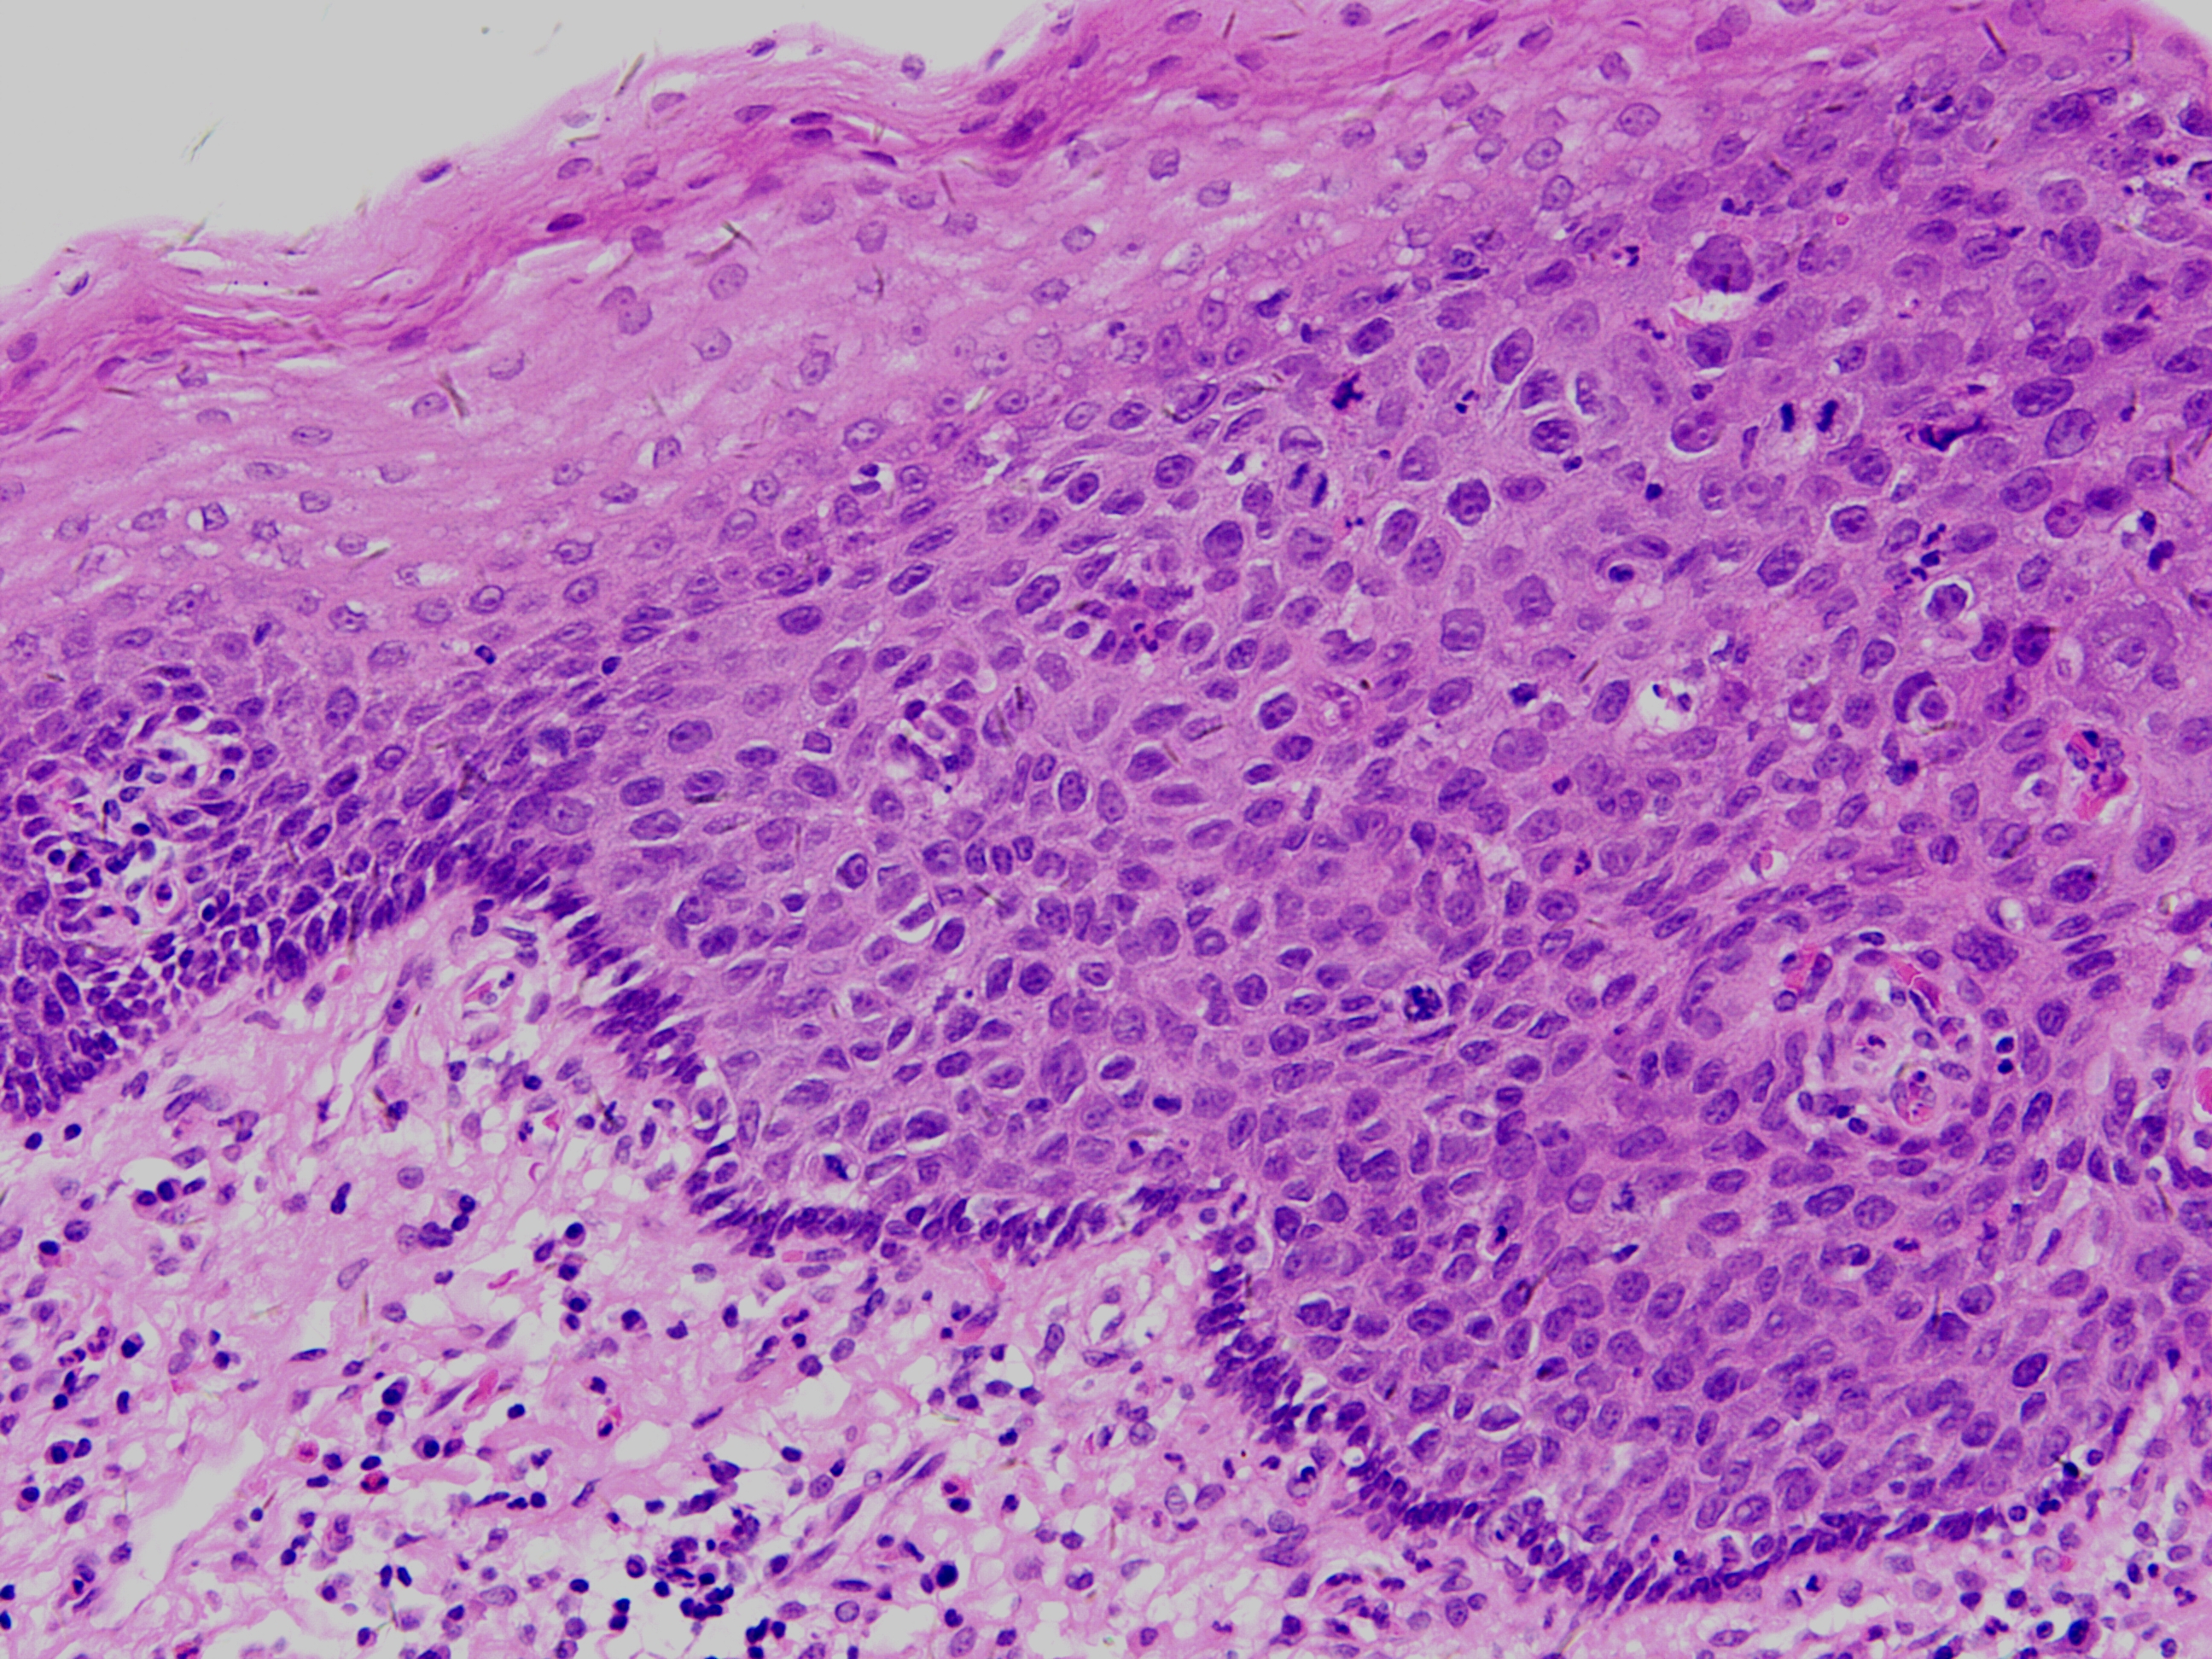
Above: 20× objective.
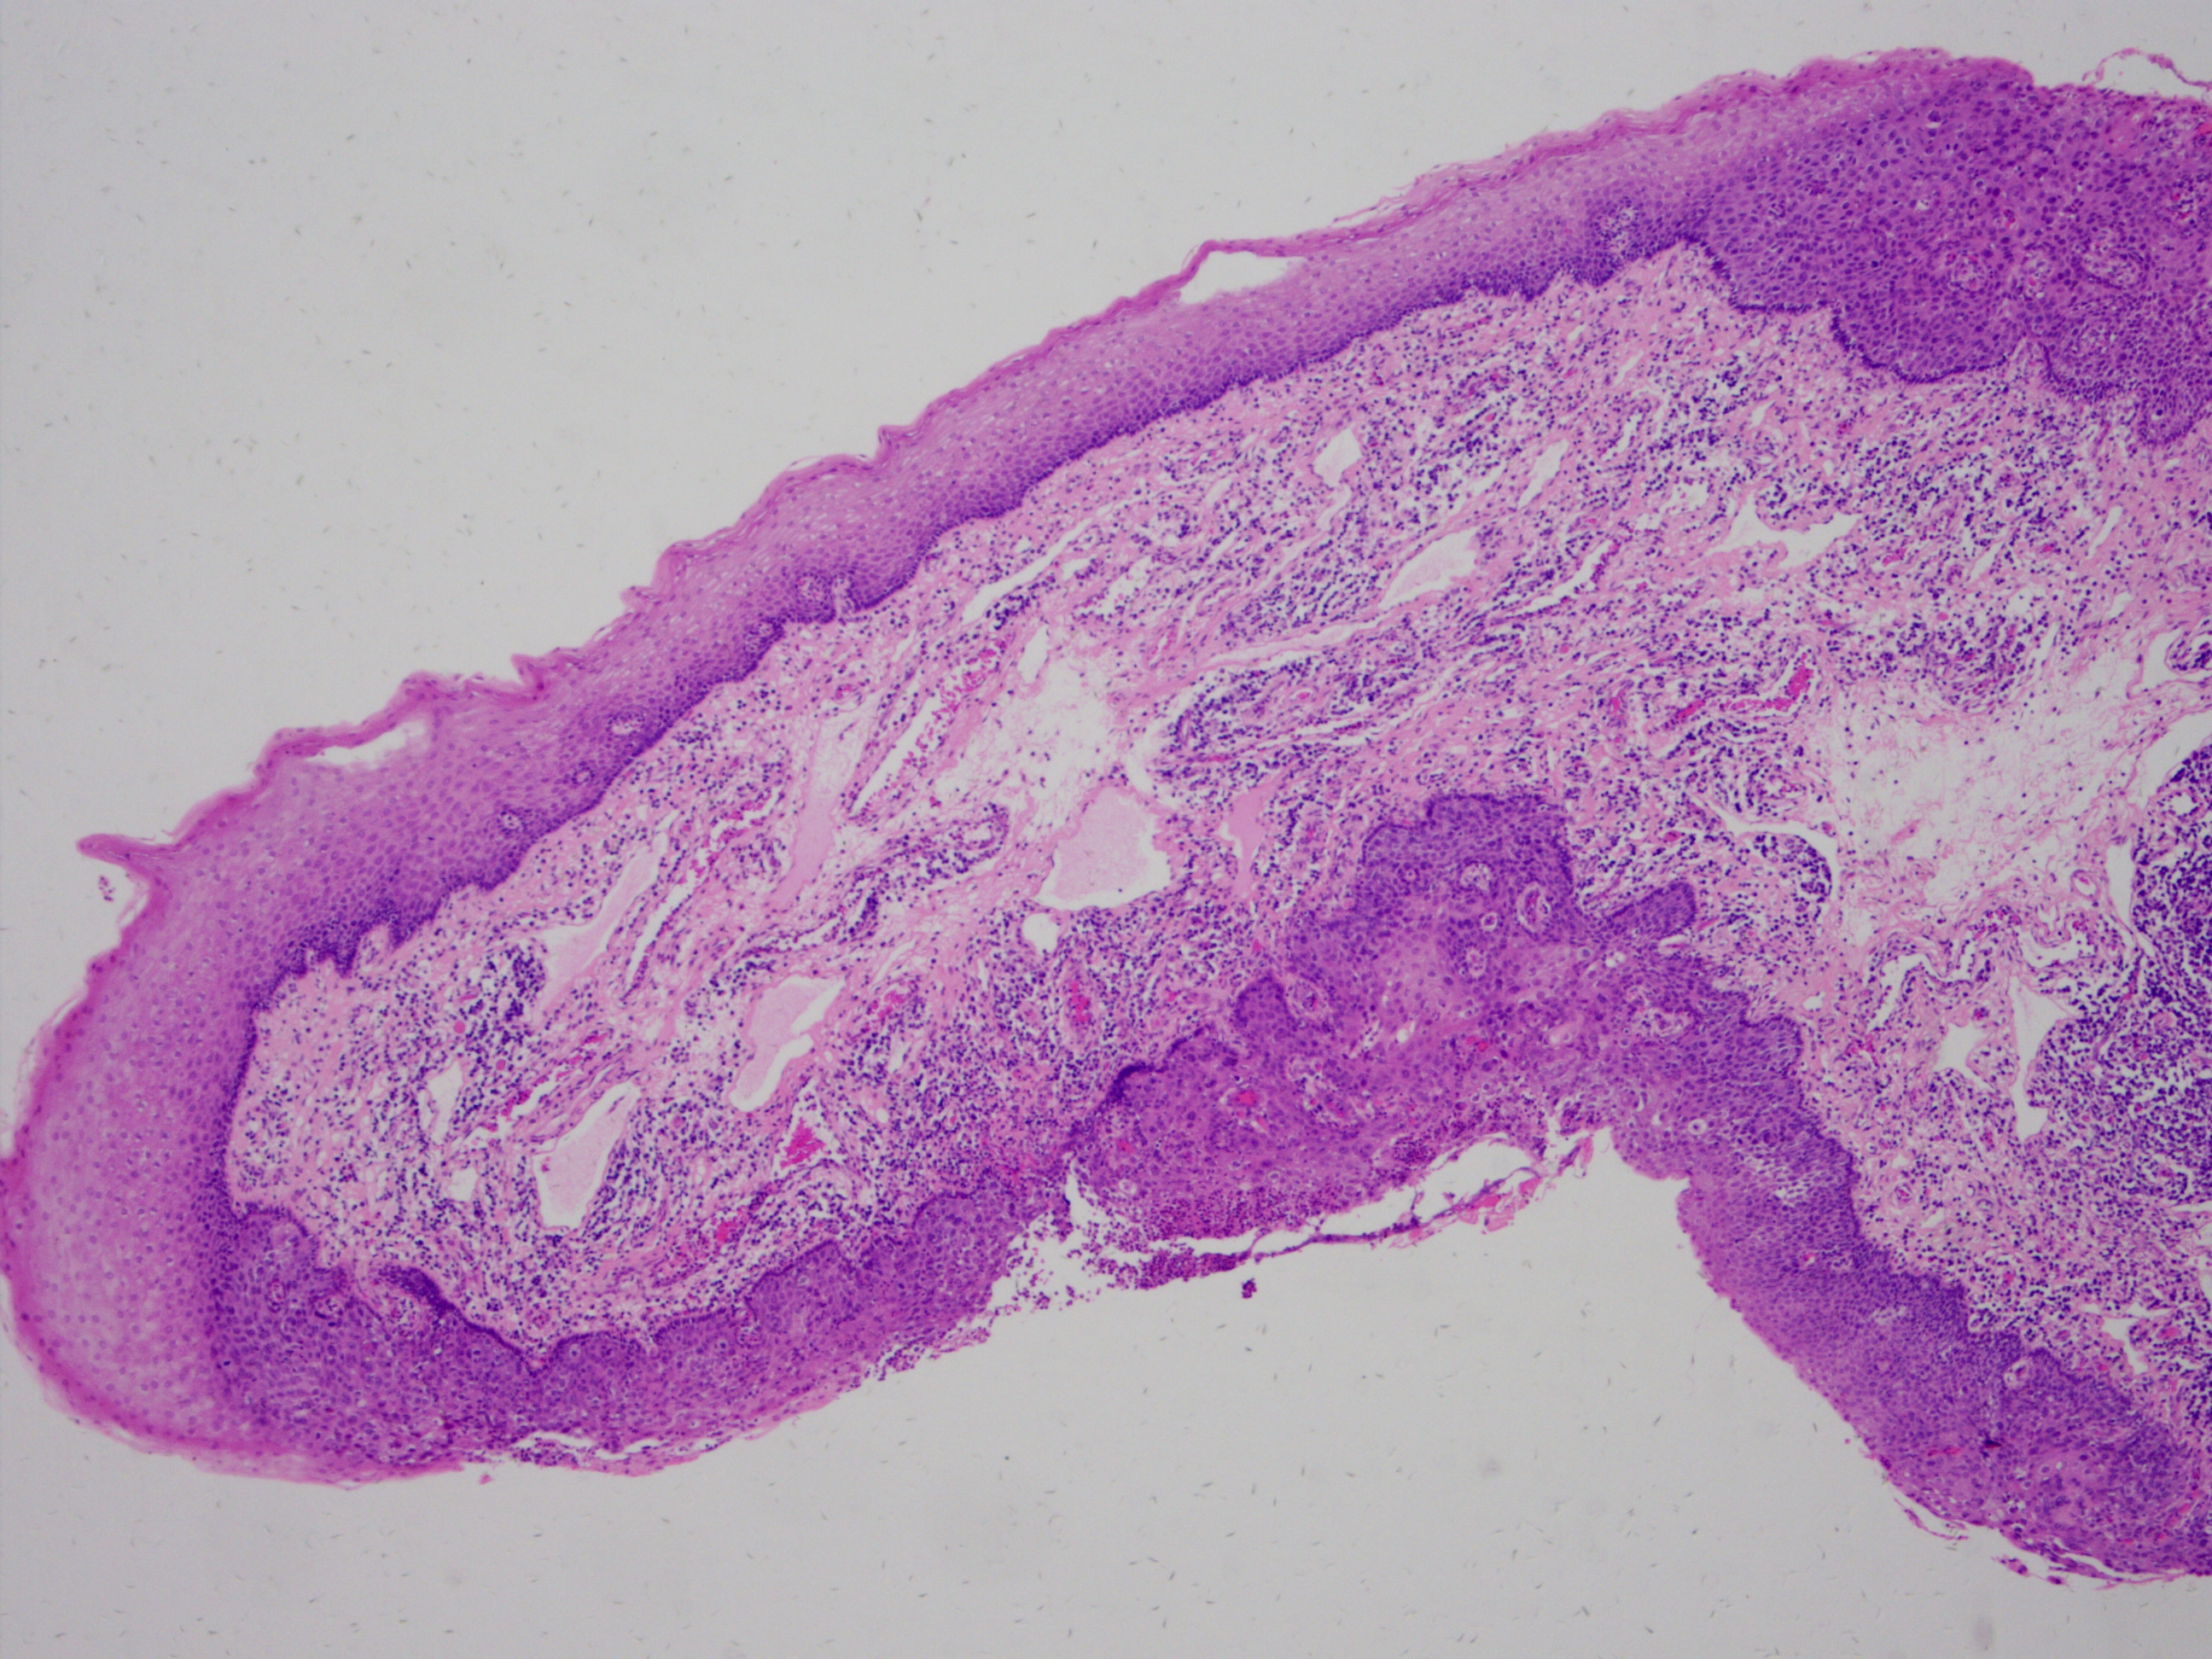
Above: 4× objective.
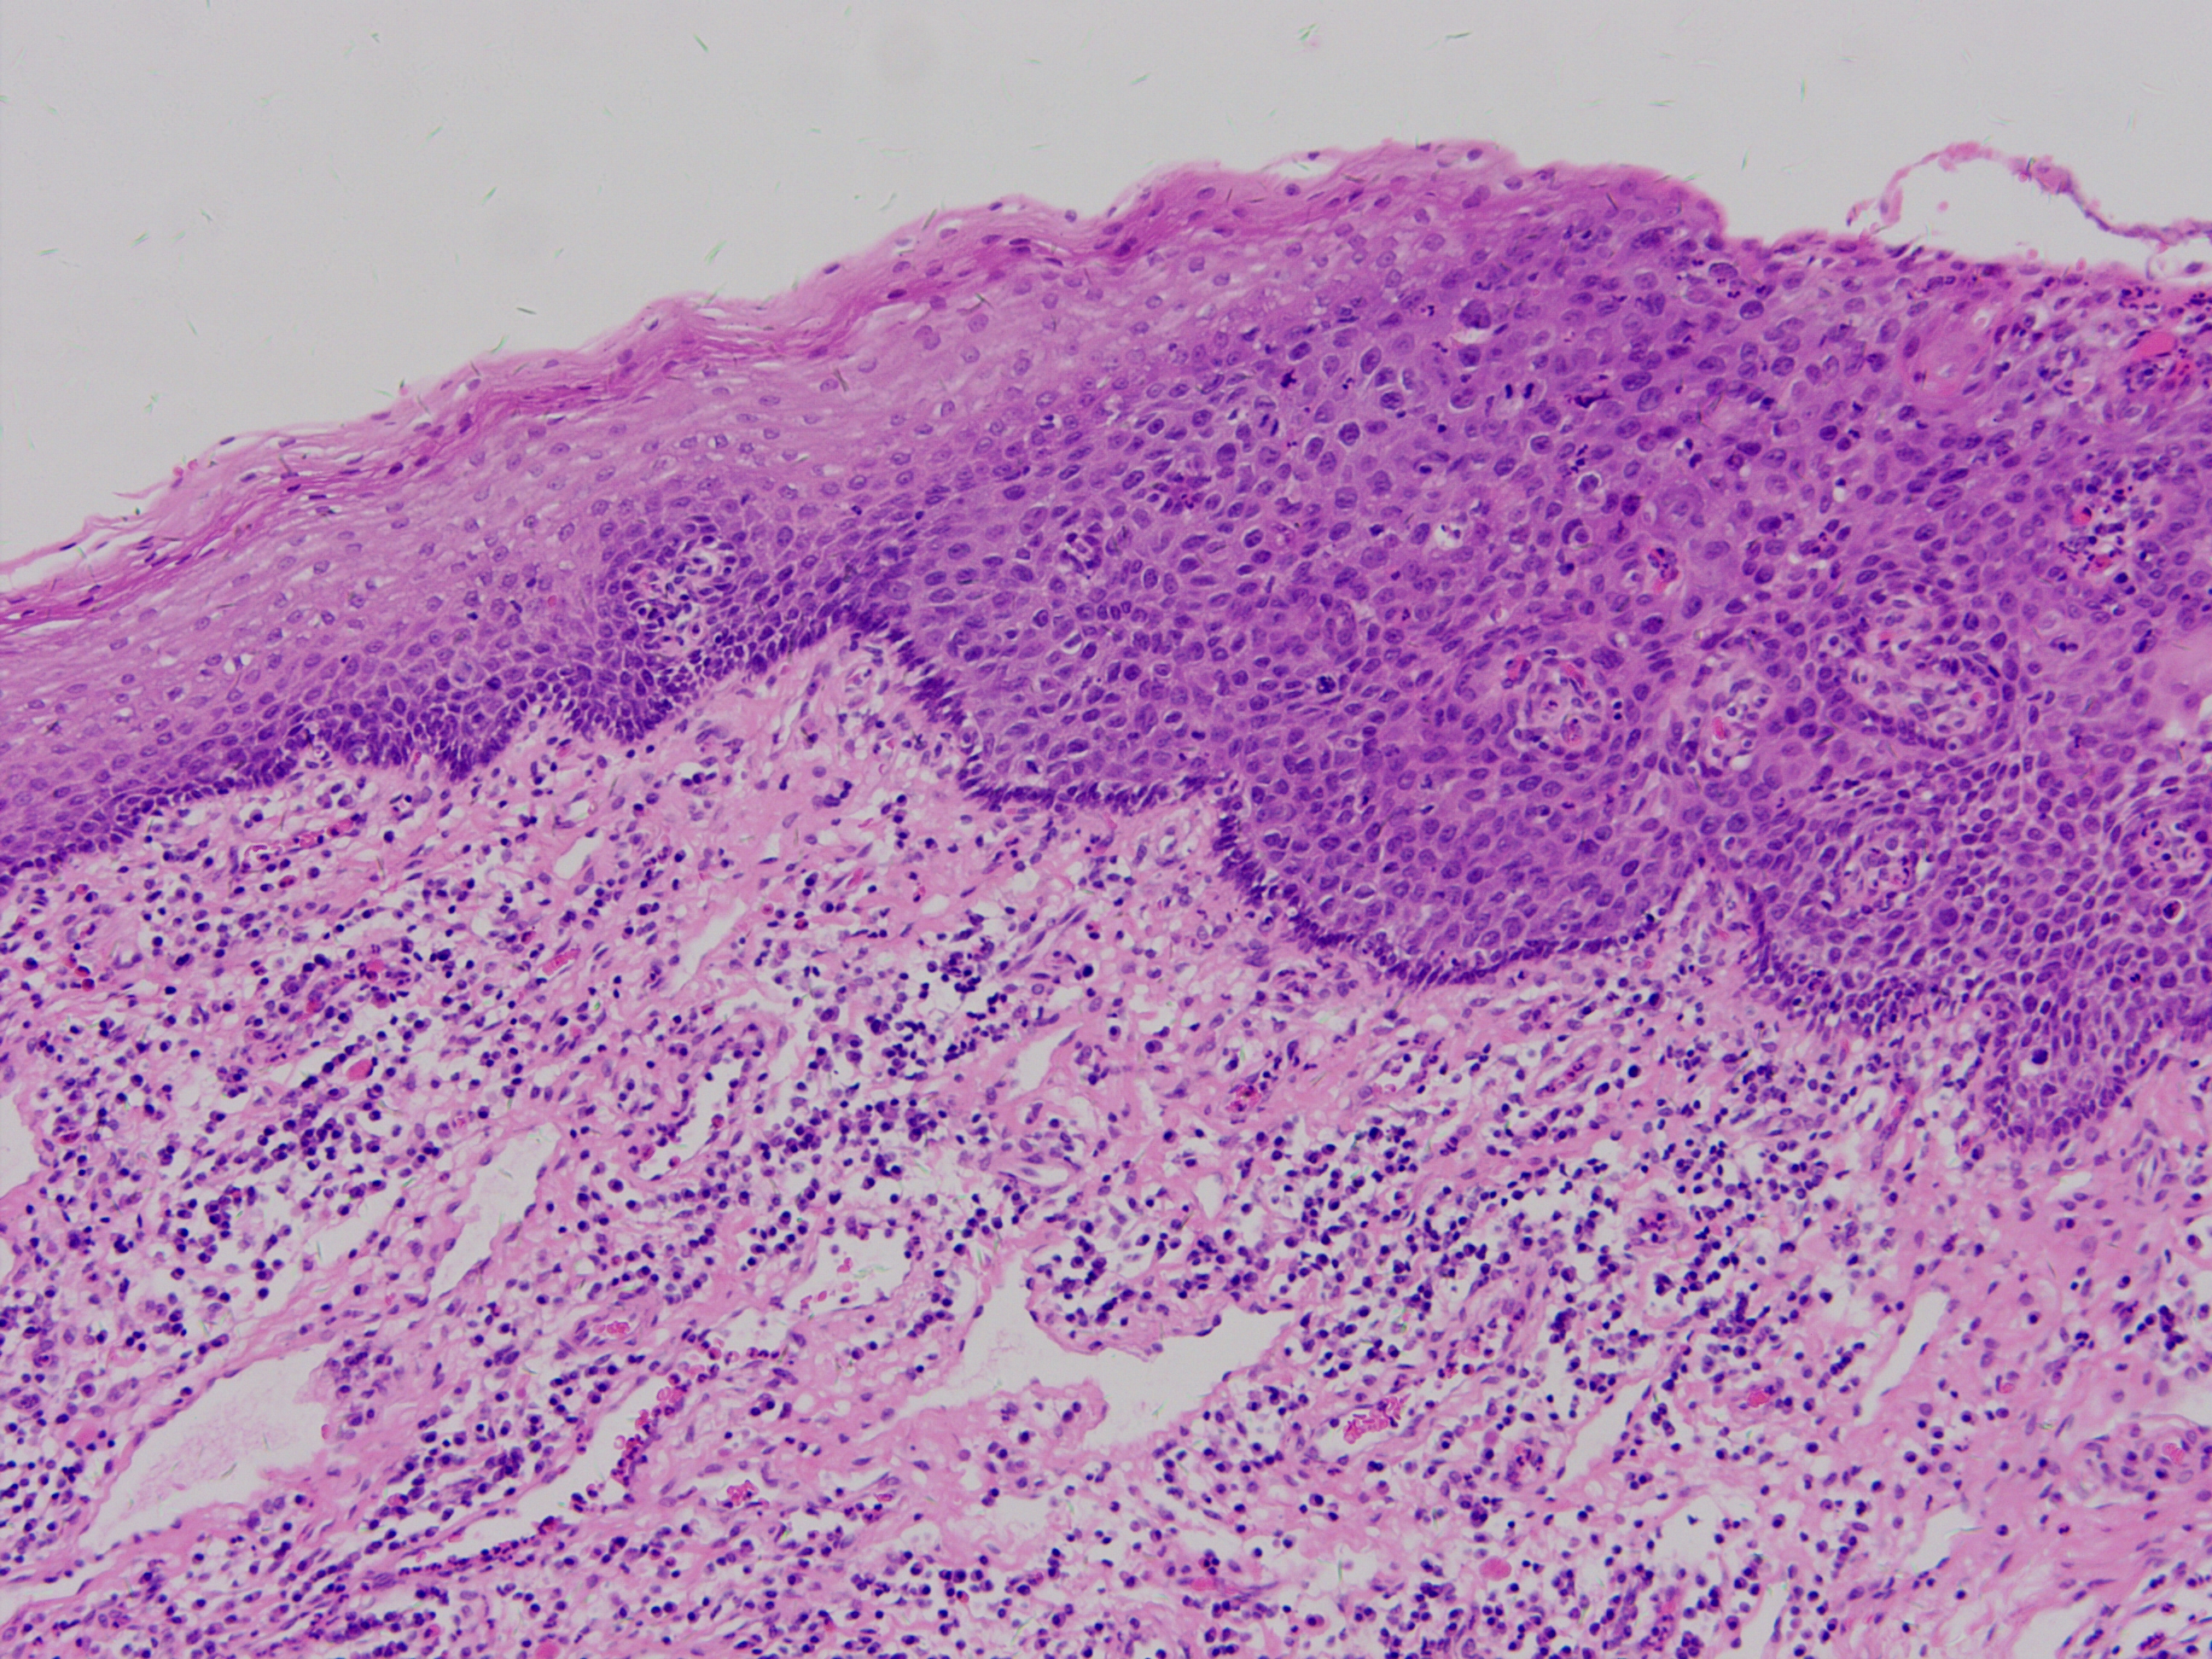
Above: 10× objective.
Light microscopy, hematoxylin and eosin stain, tissue from the tongue. In view is the lesion.
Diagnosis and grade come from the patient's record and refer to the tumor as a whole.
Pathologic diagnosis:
Oral squamous cell carcinoma, moderately differentiated.